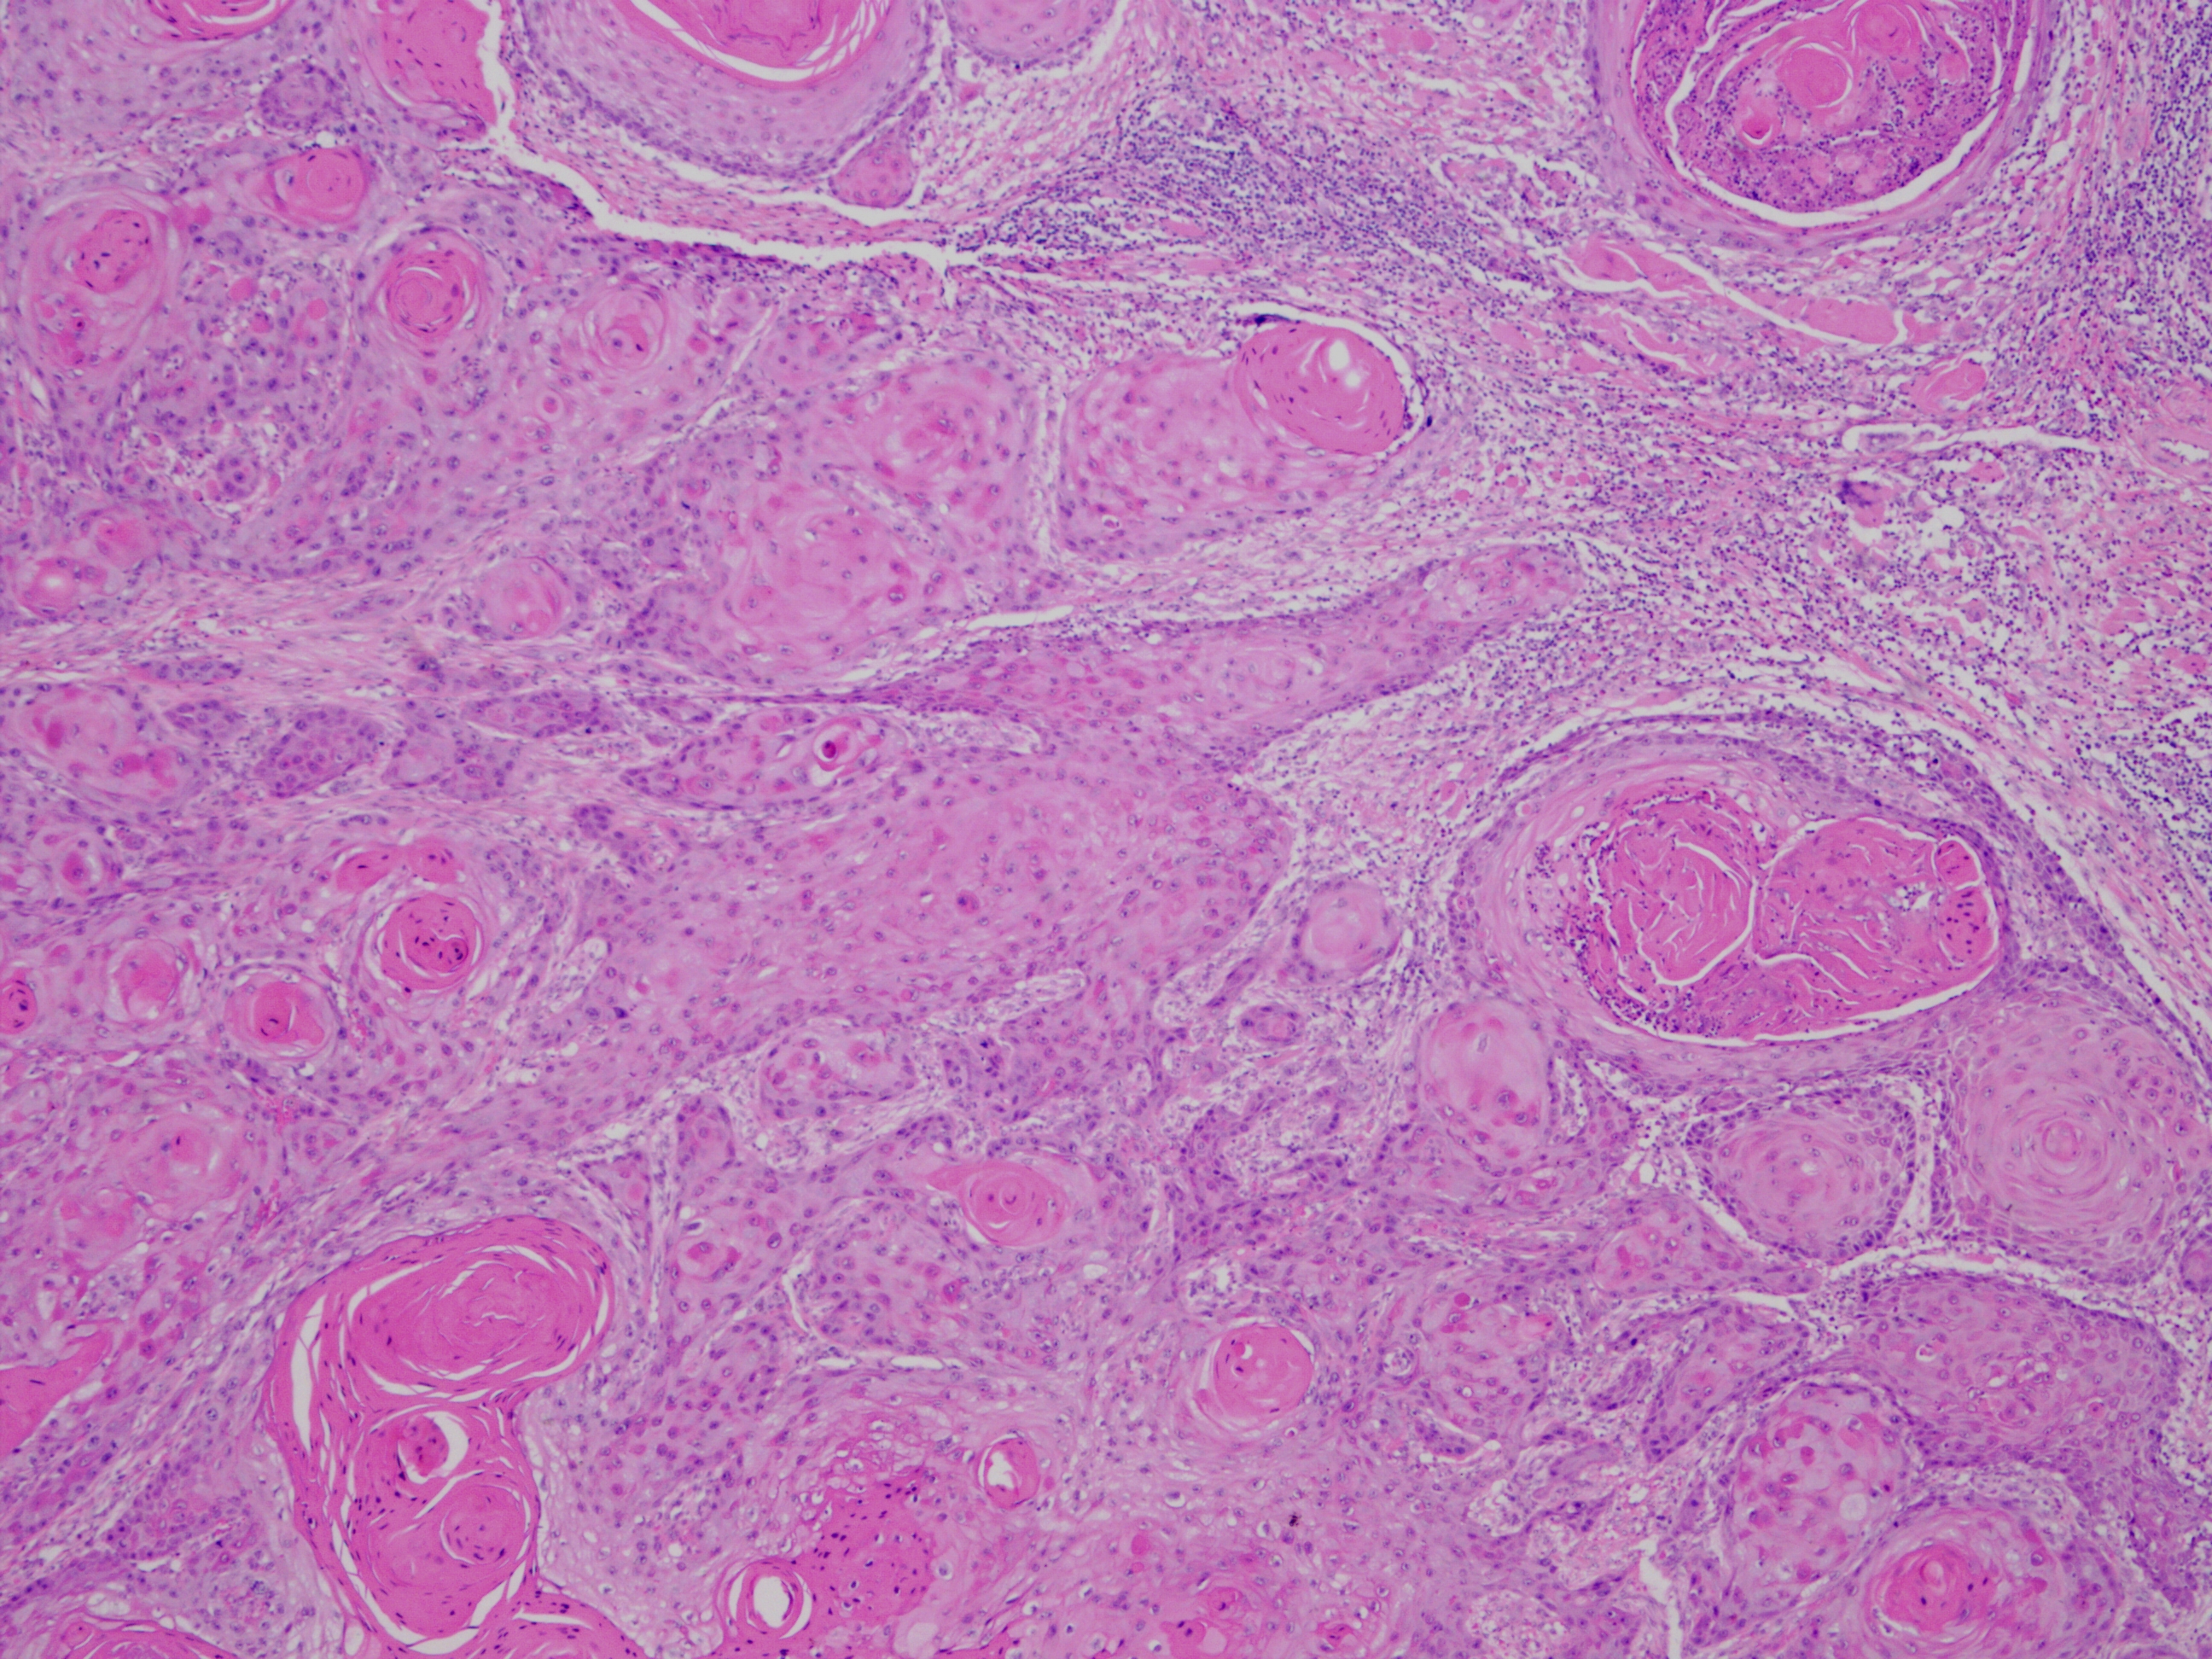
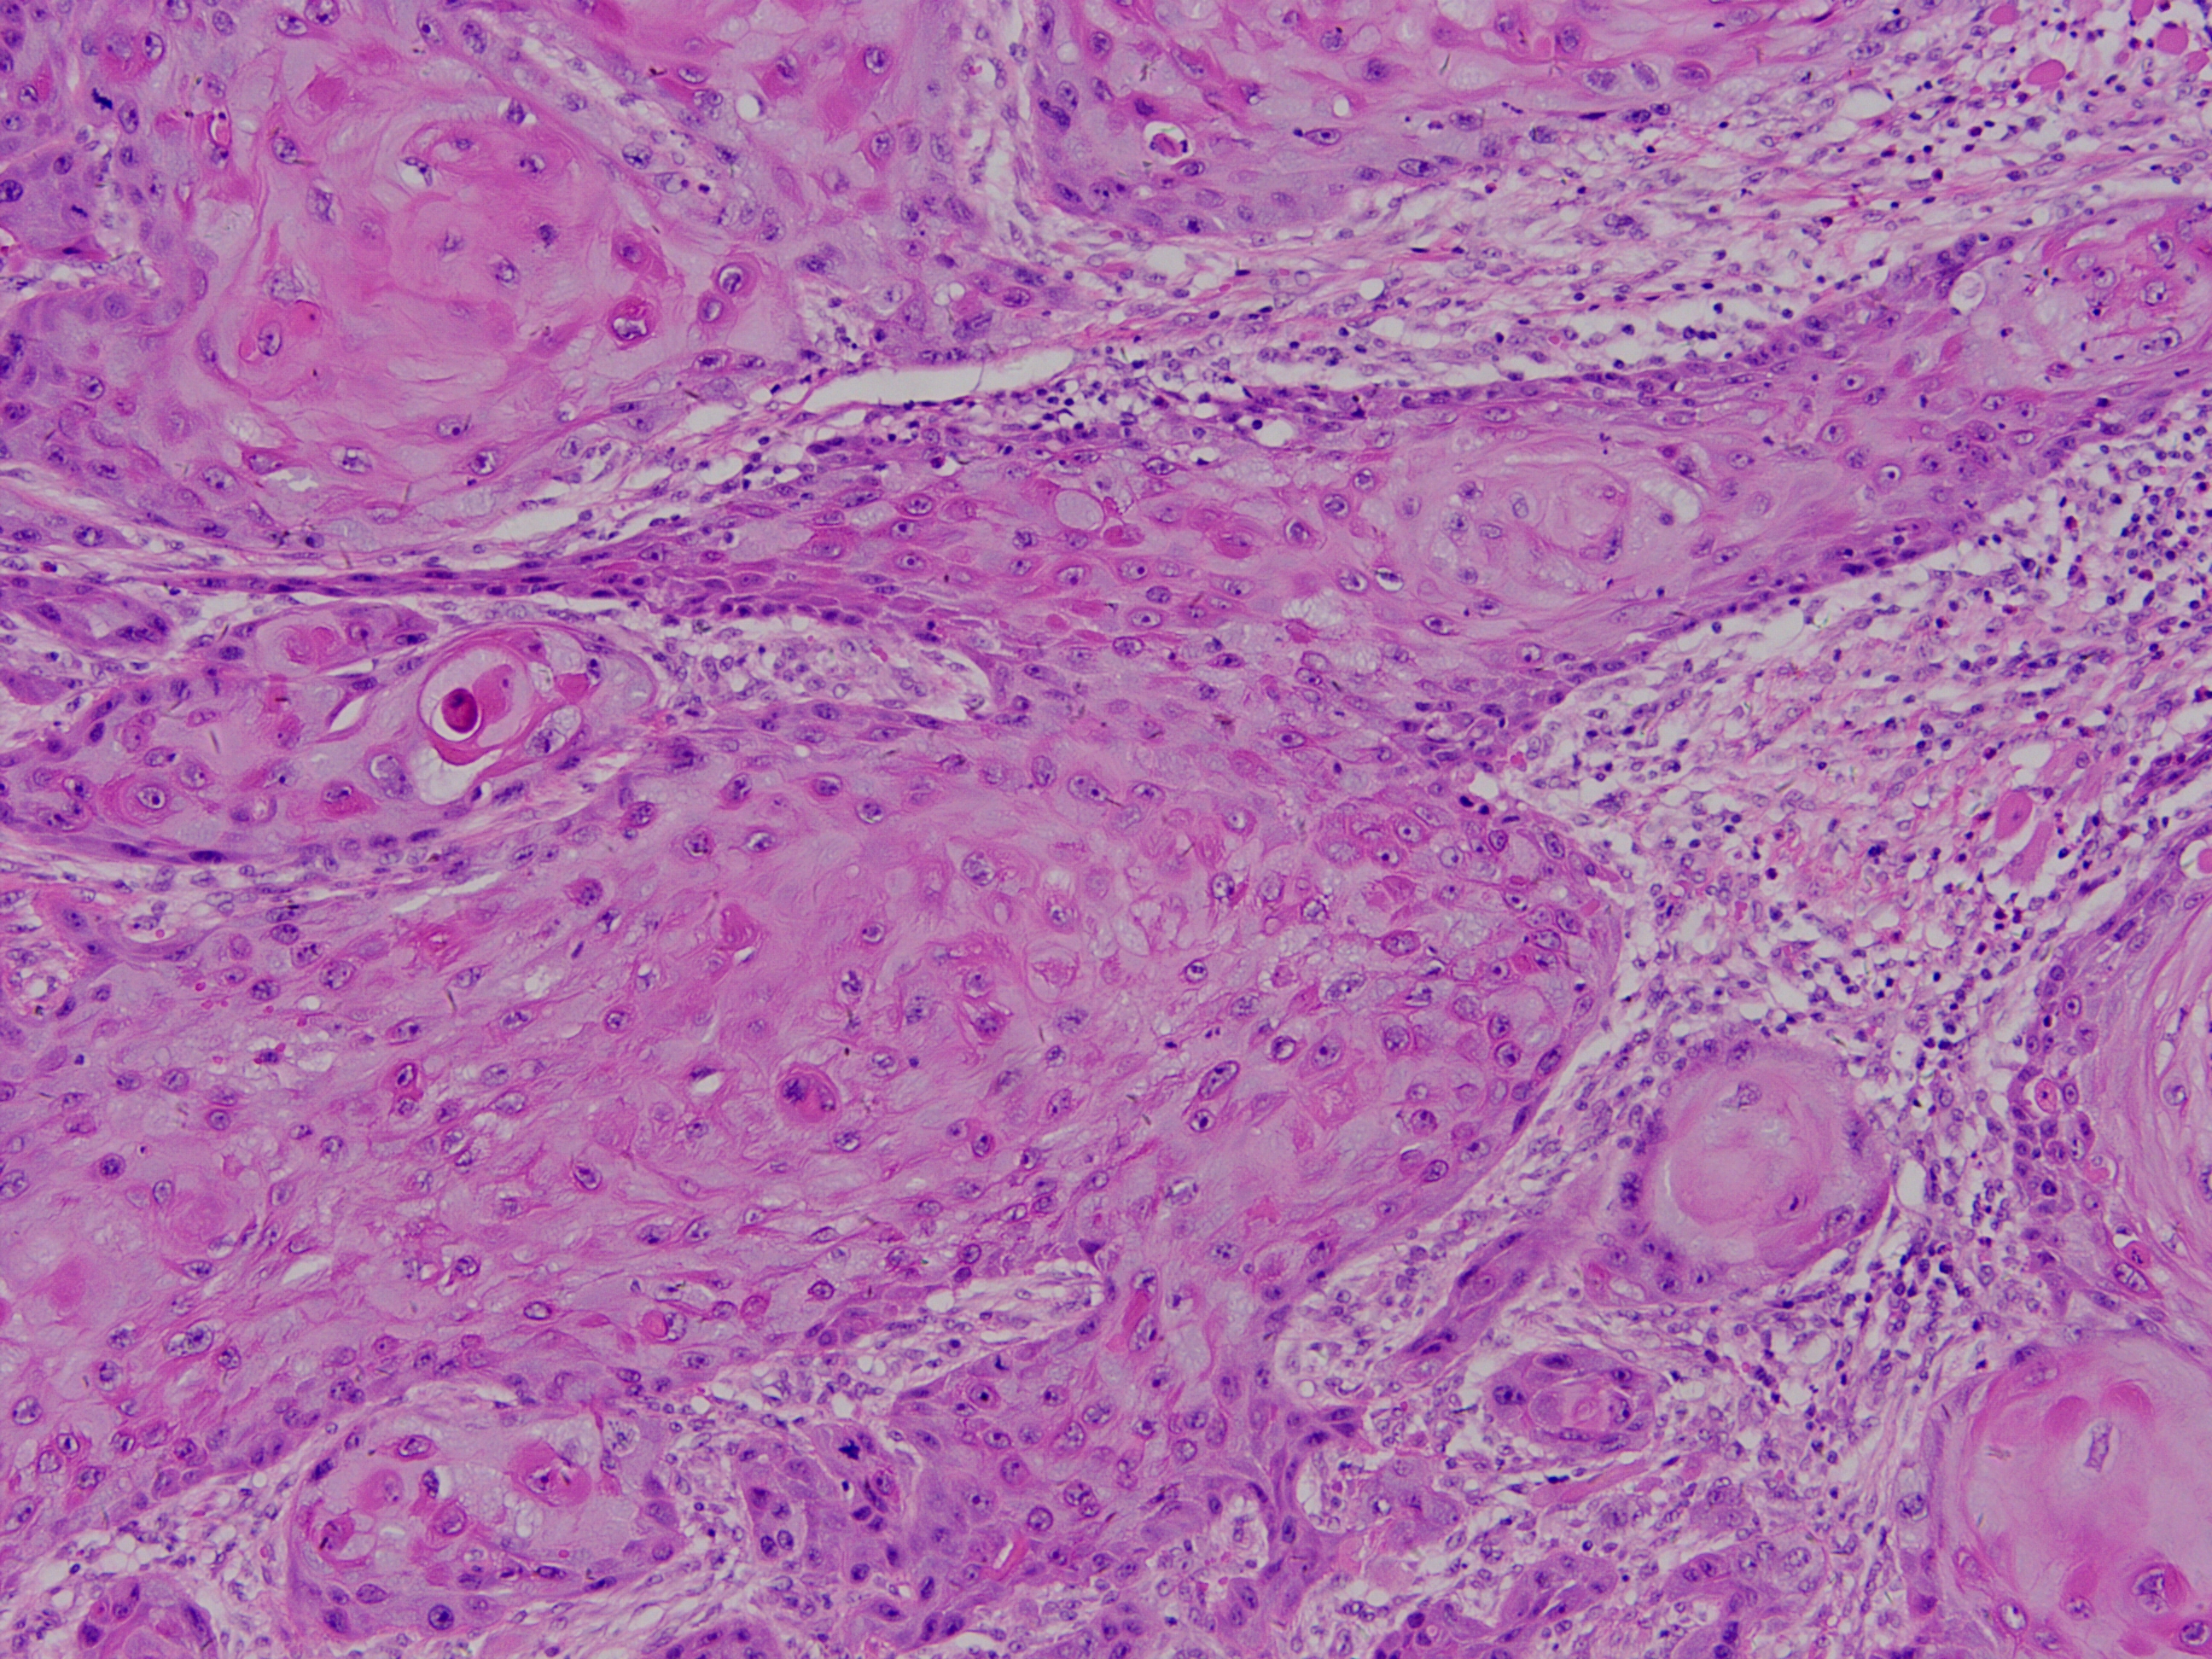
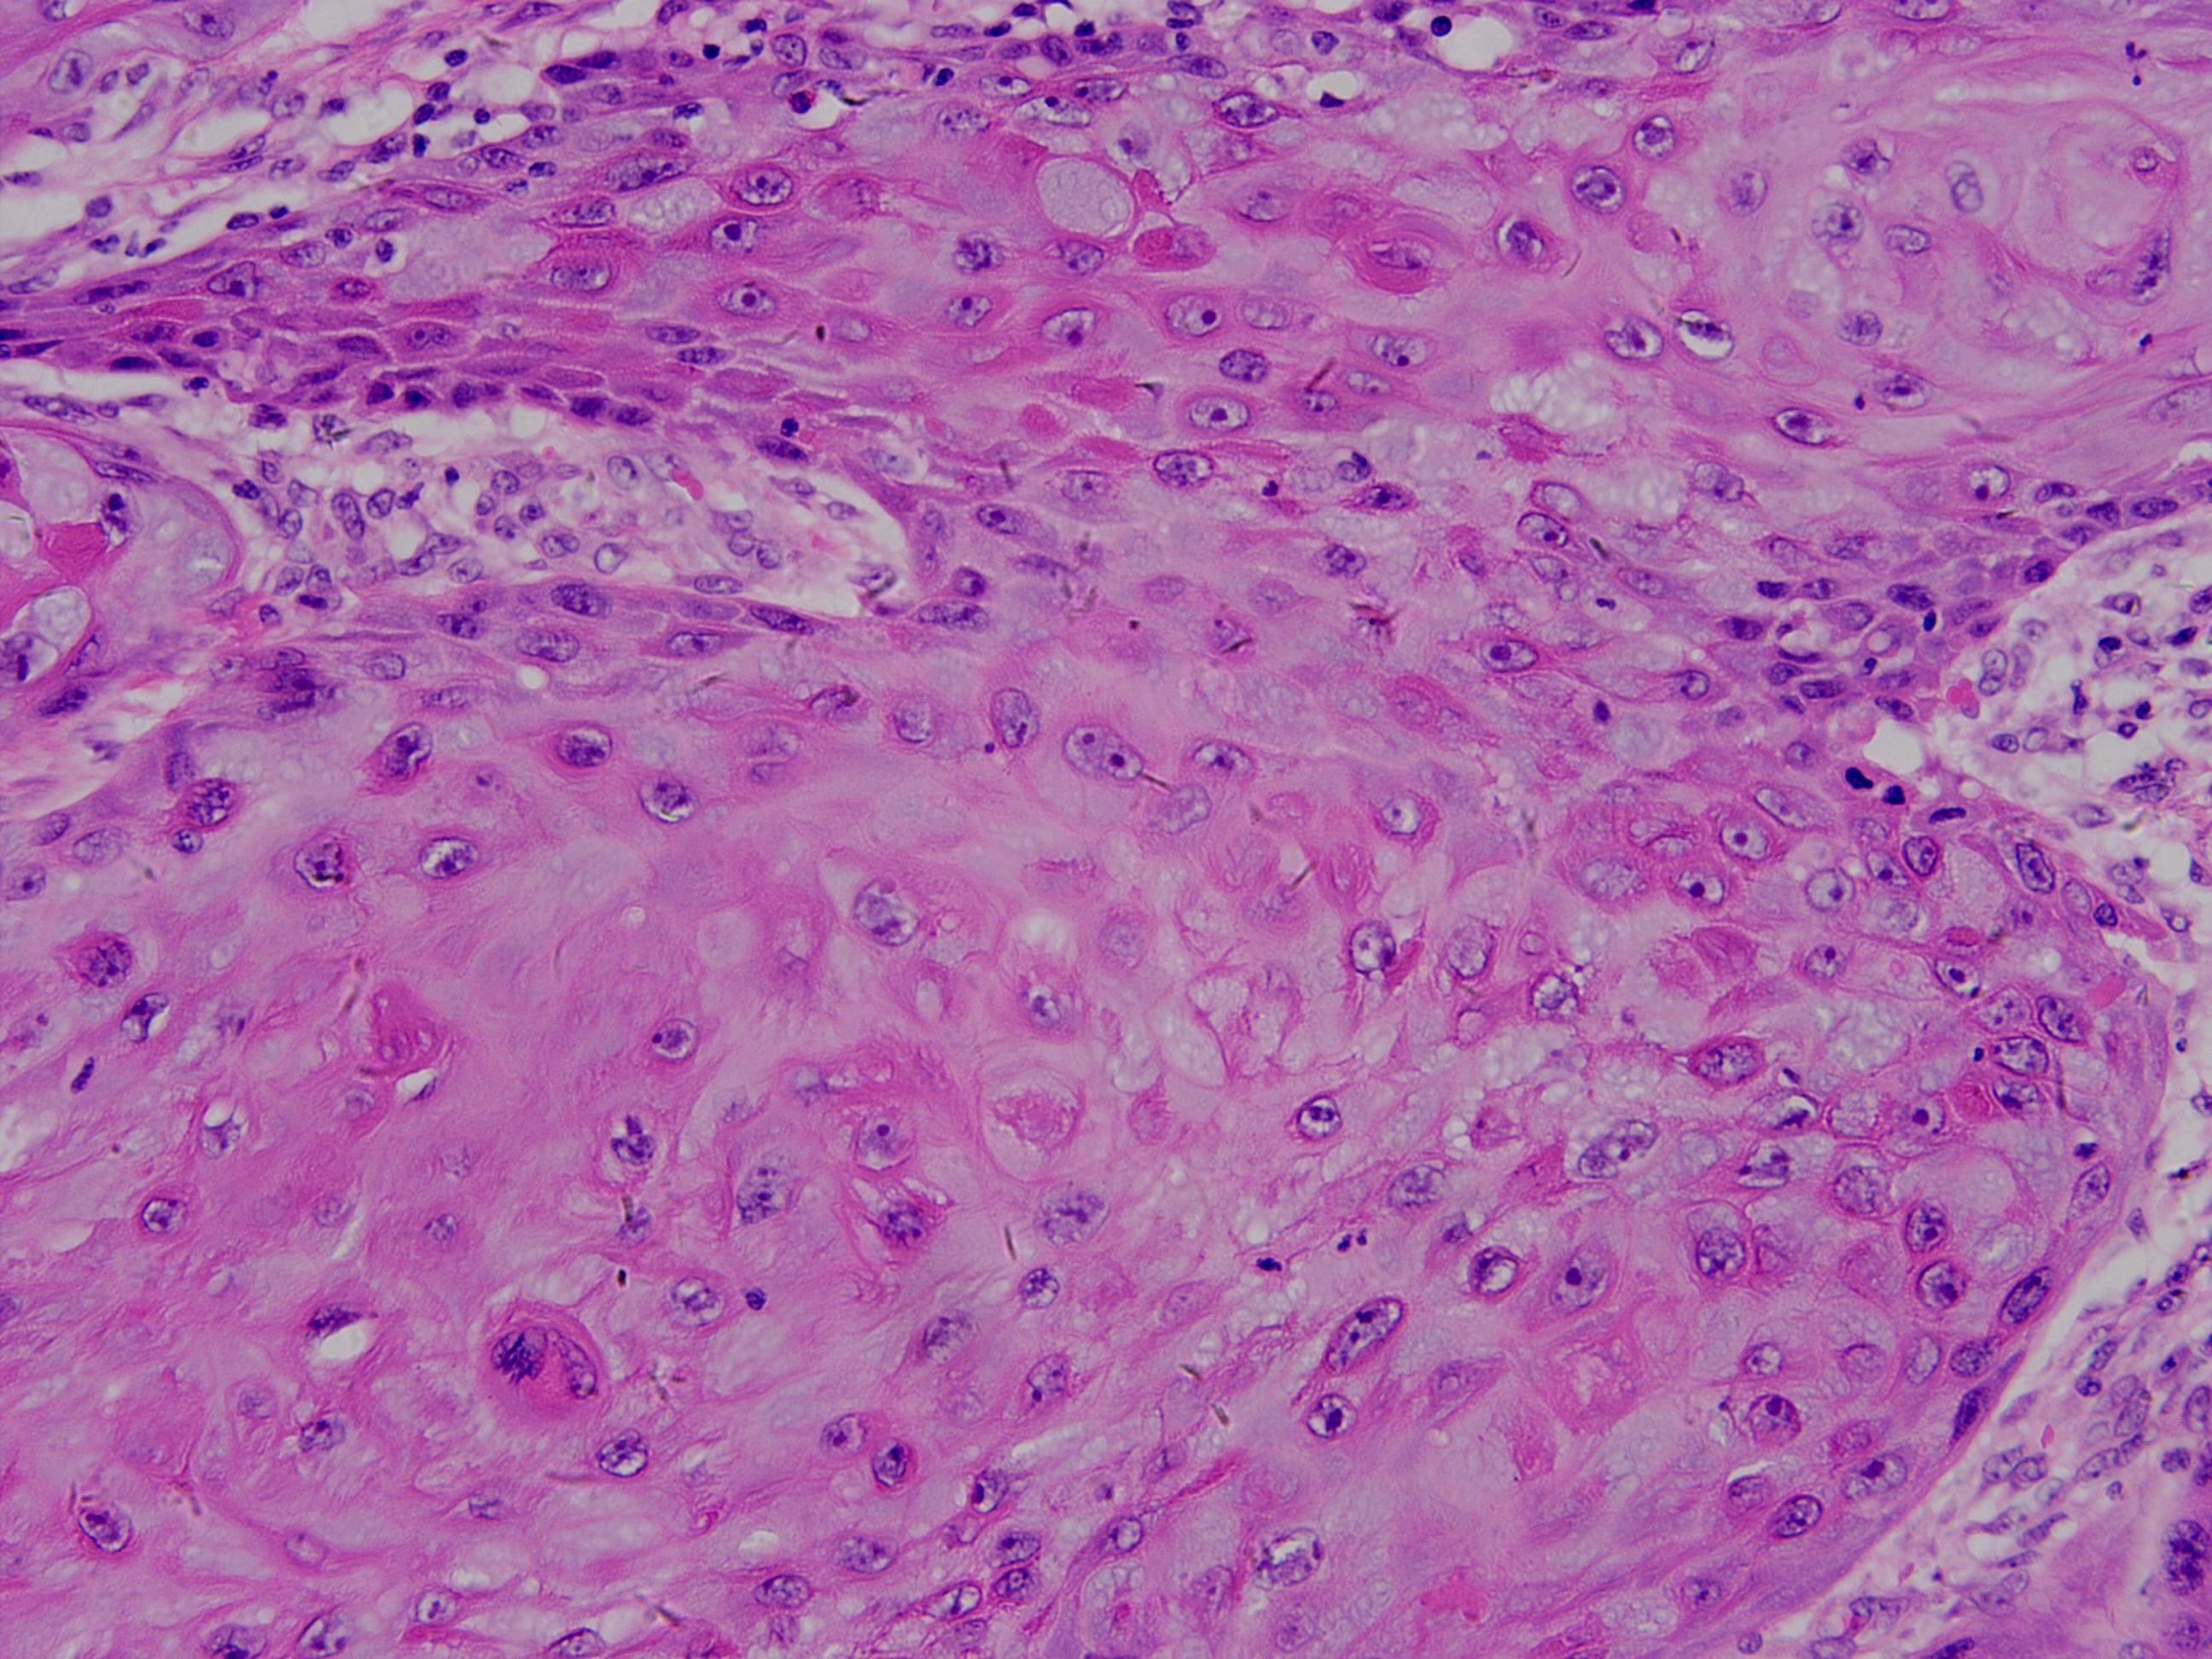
Light microscopy, hematoxylin and eosin stain, tissue from the tongue. In view is the center of the lesion with objectives of 4×, 10× and 20×, in that order.
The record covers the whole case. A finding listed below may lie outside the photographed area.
Diagnosis: squamous cell carcinoma
Tumor differentiation: well differentiated
Perineural invasion (PNI): not recorded
Vascular invasion: not recorded
Metastasis to head and neck lymph nodes: not recorded
Resection margin: clear of tumor